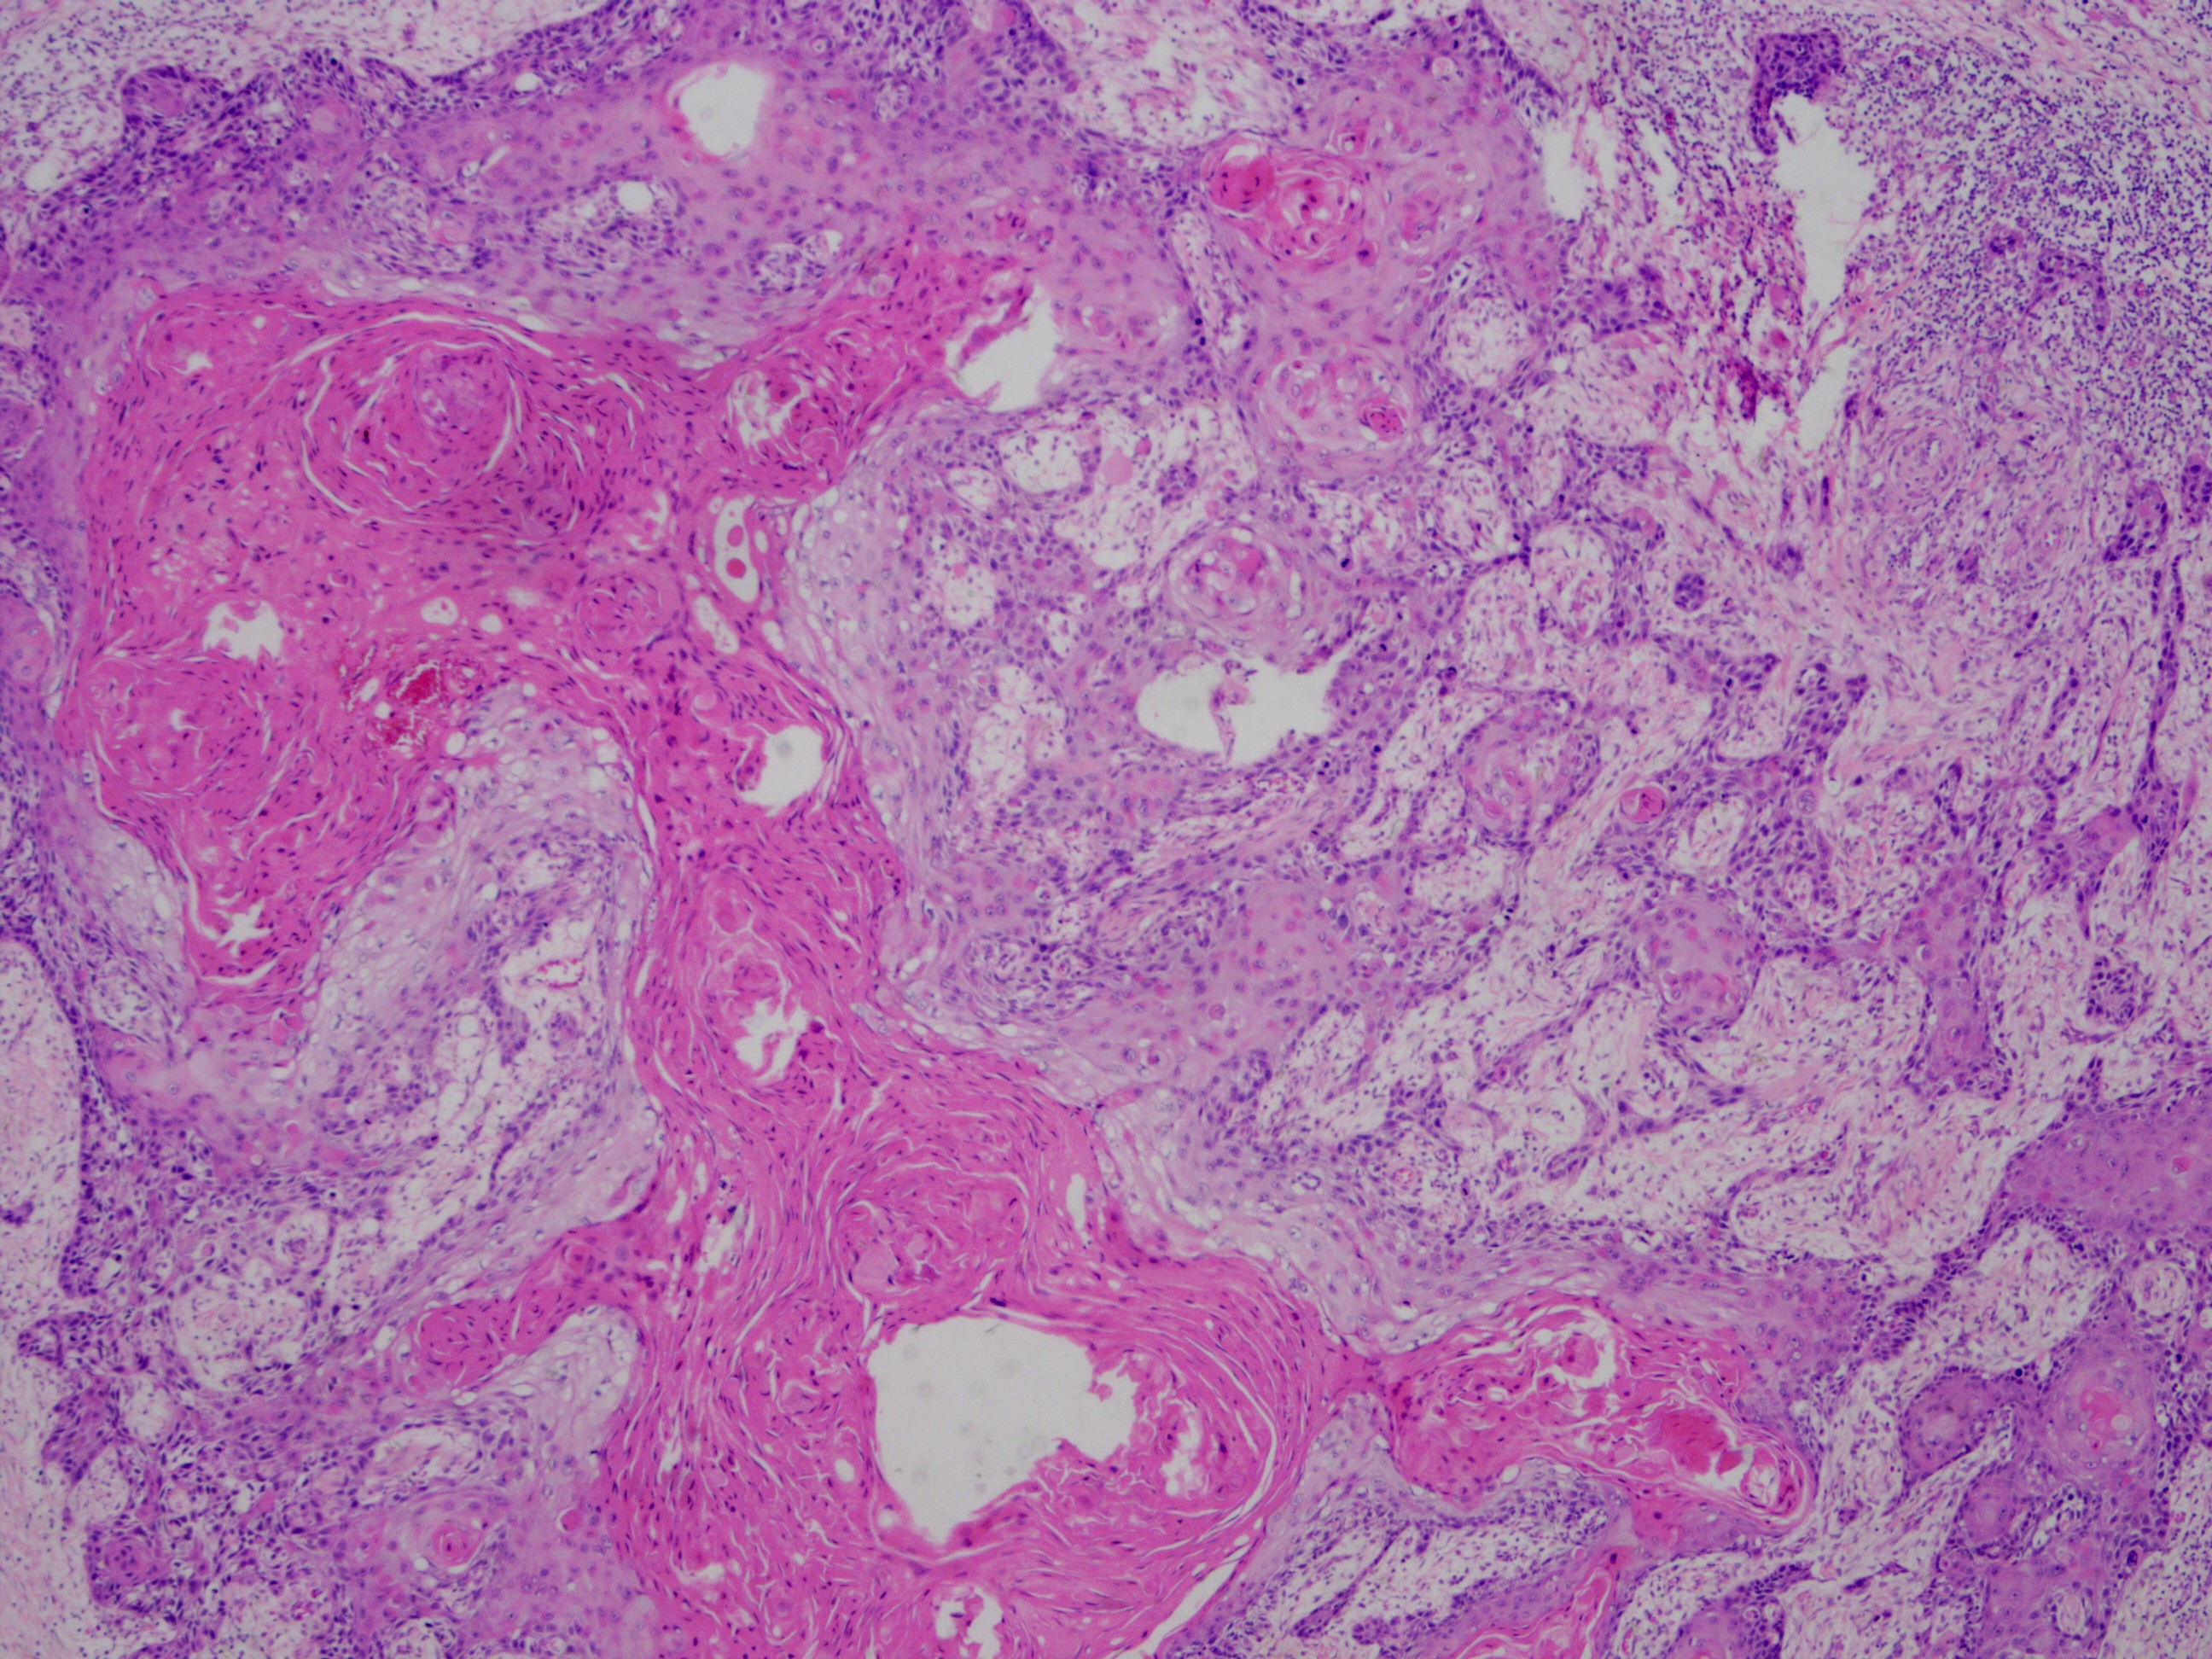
(H&E, original magnification ×40)
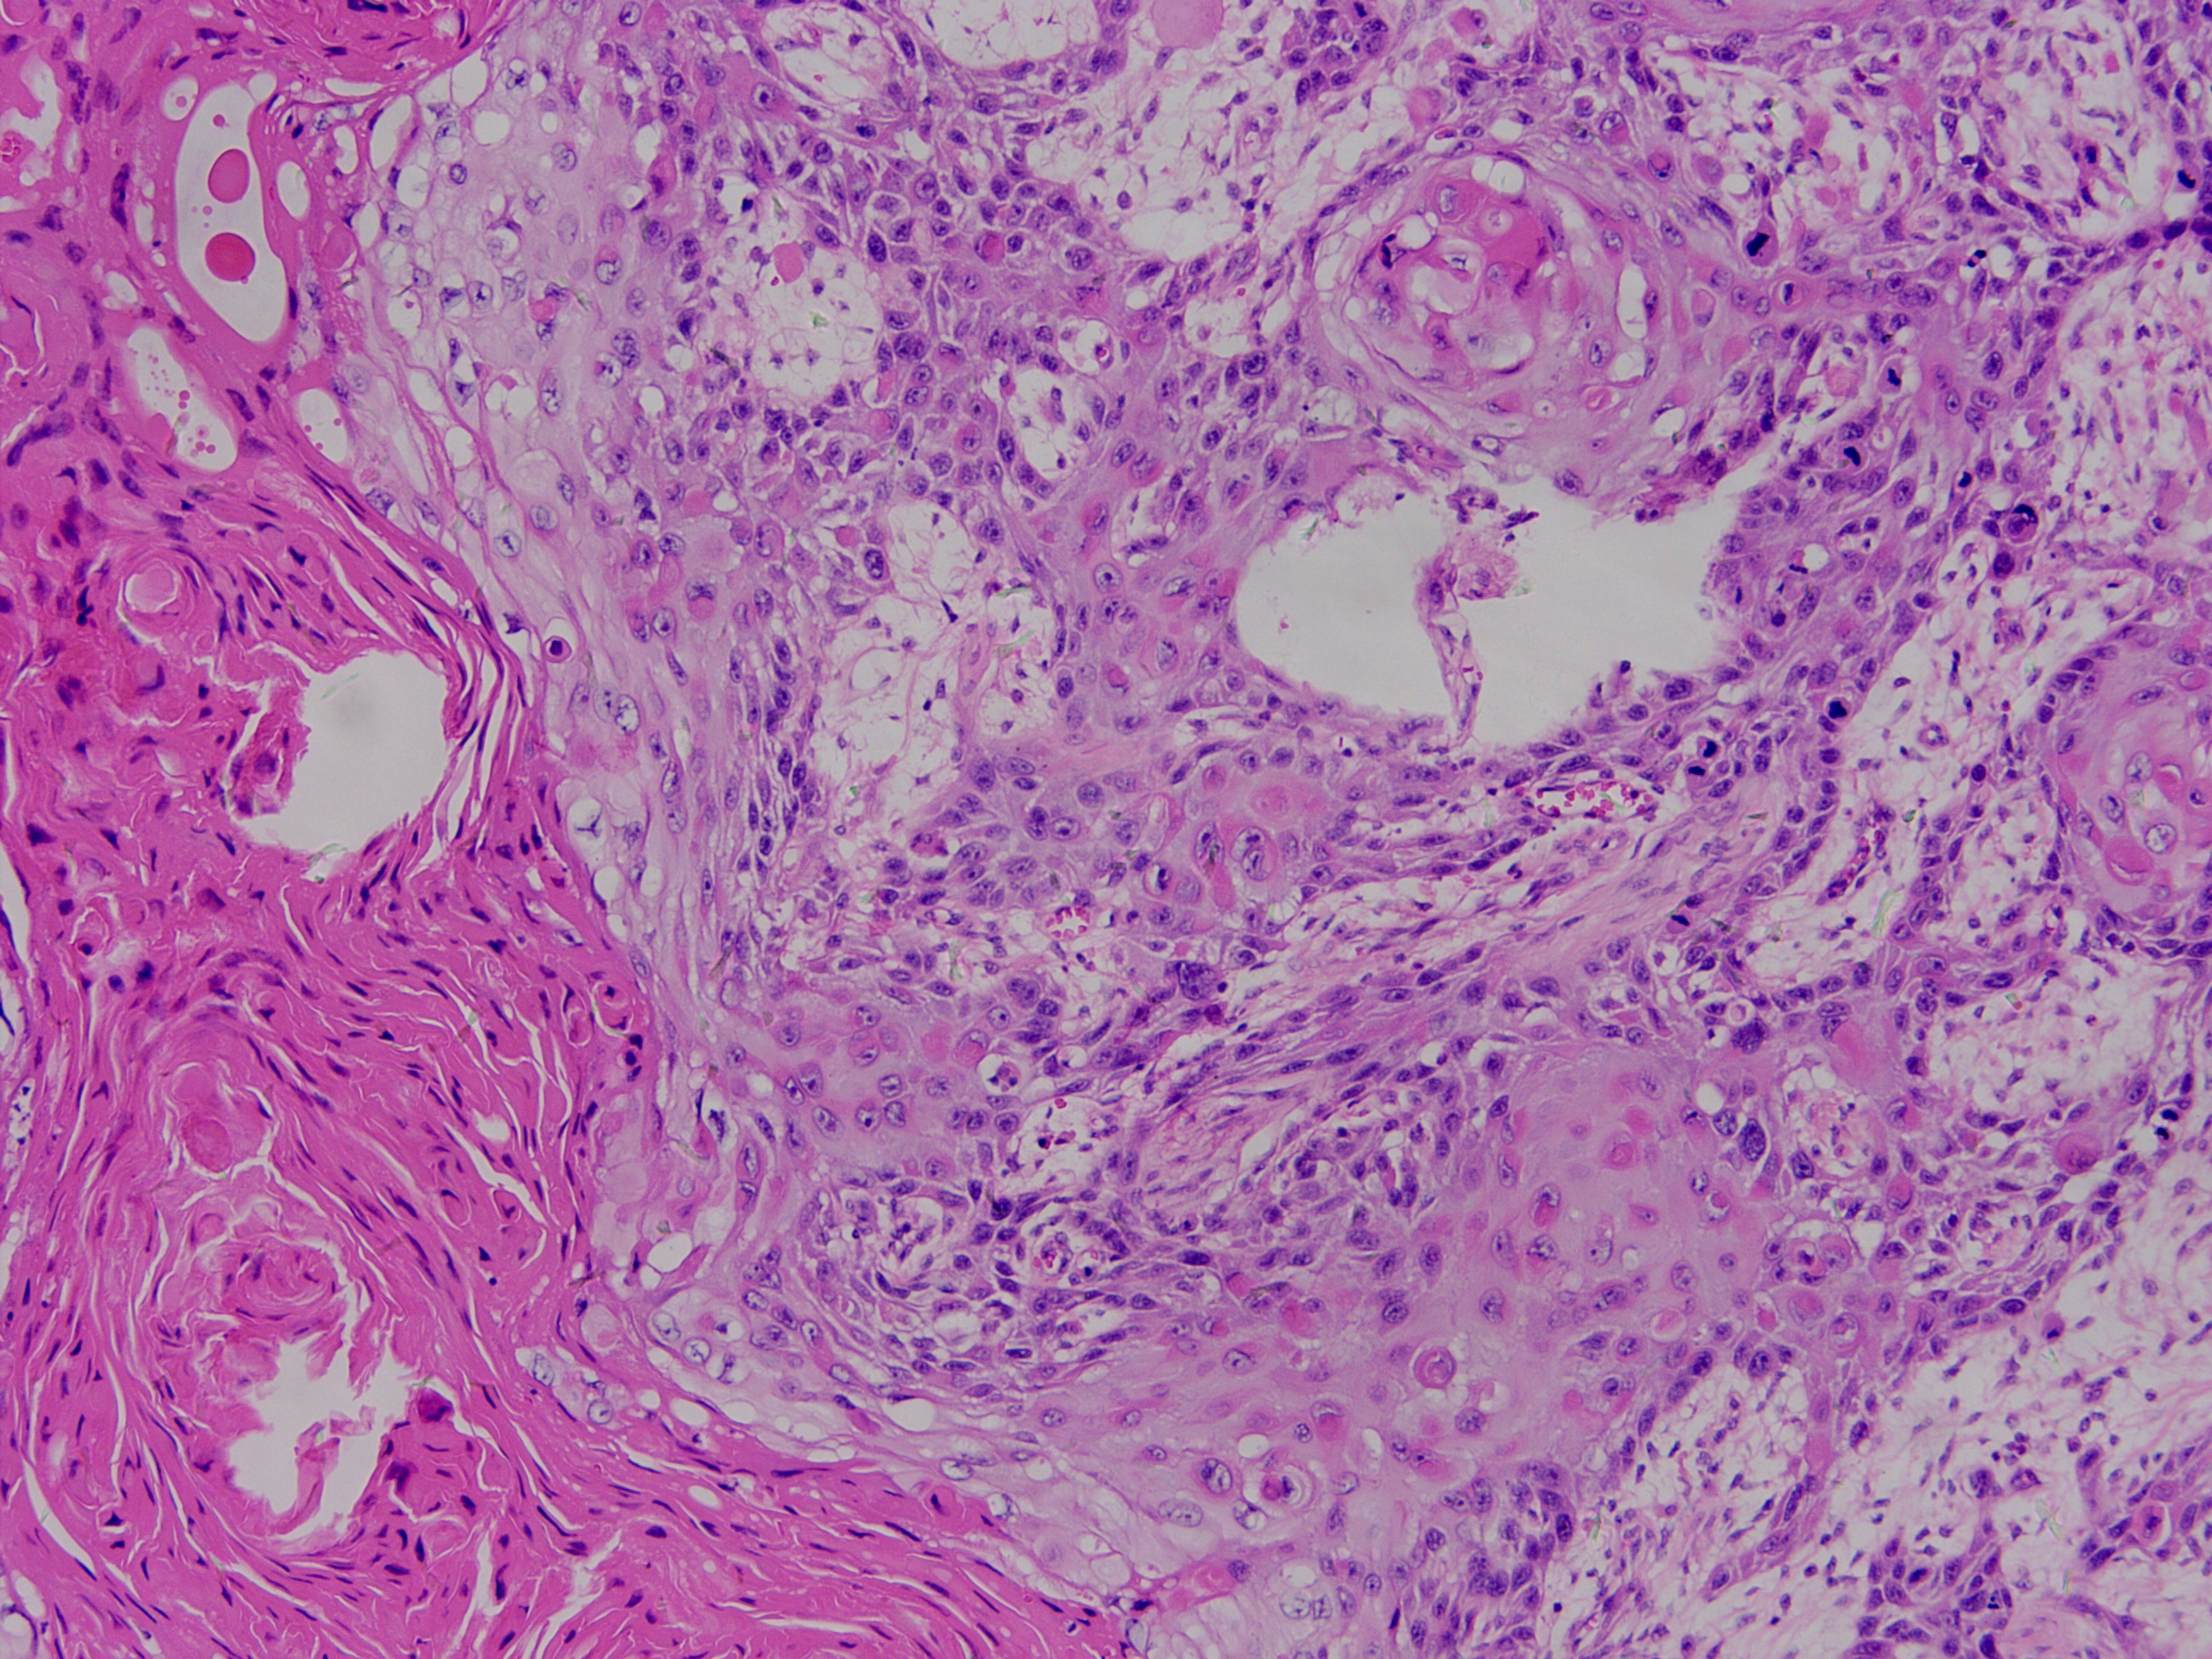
(H&E, original magnification ×100)
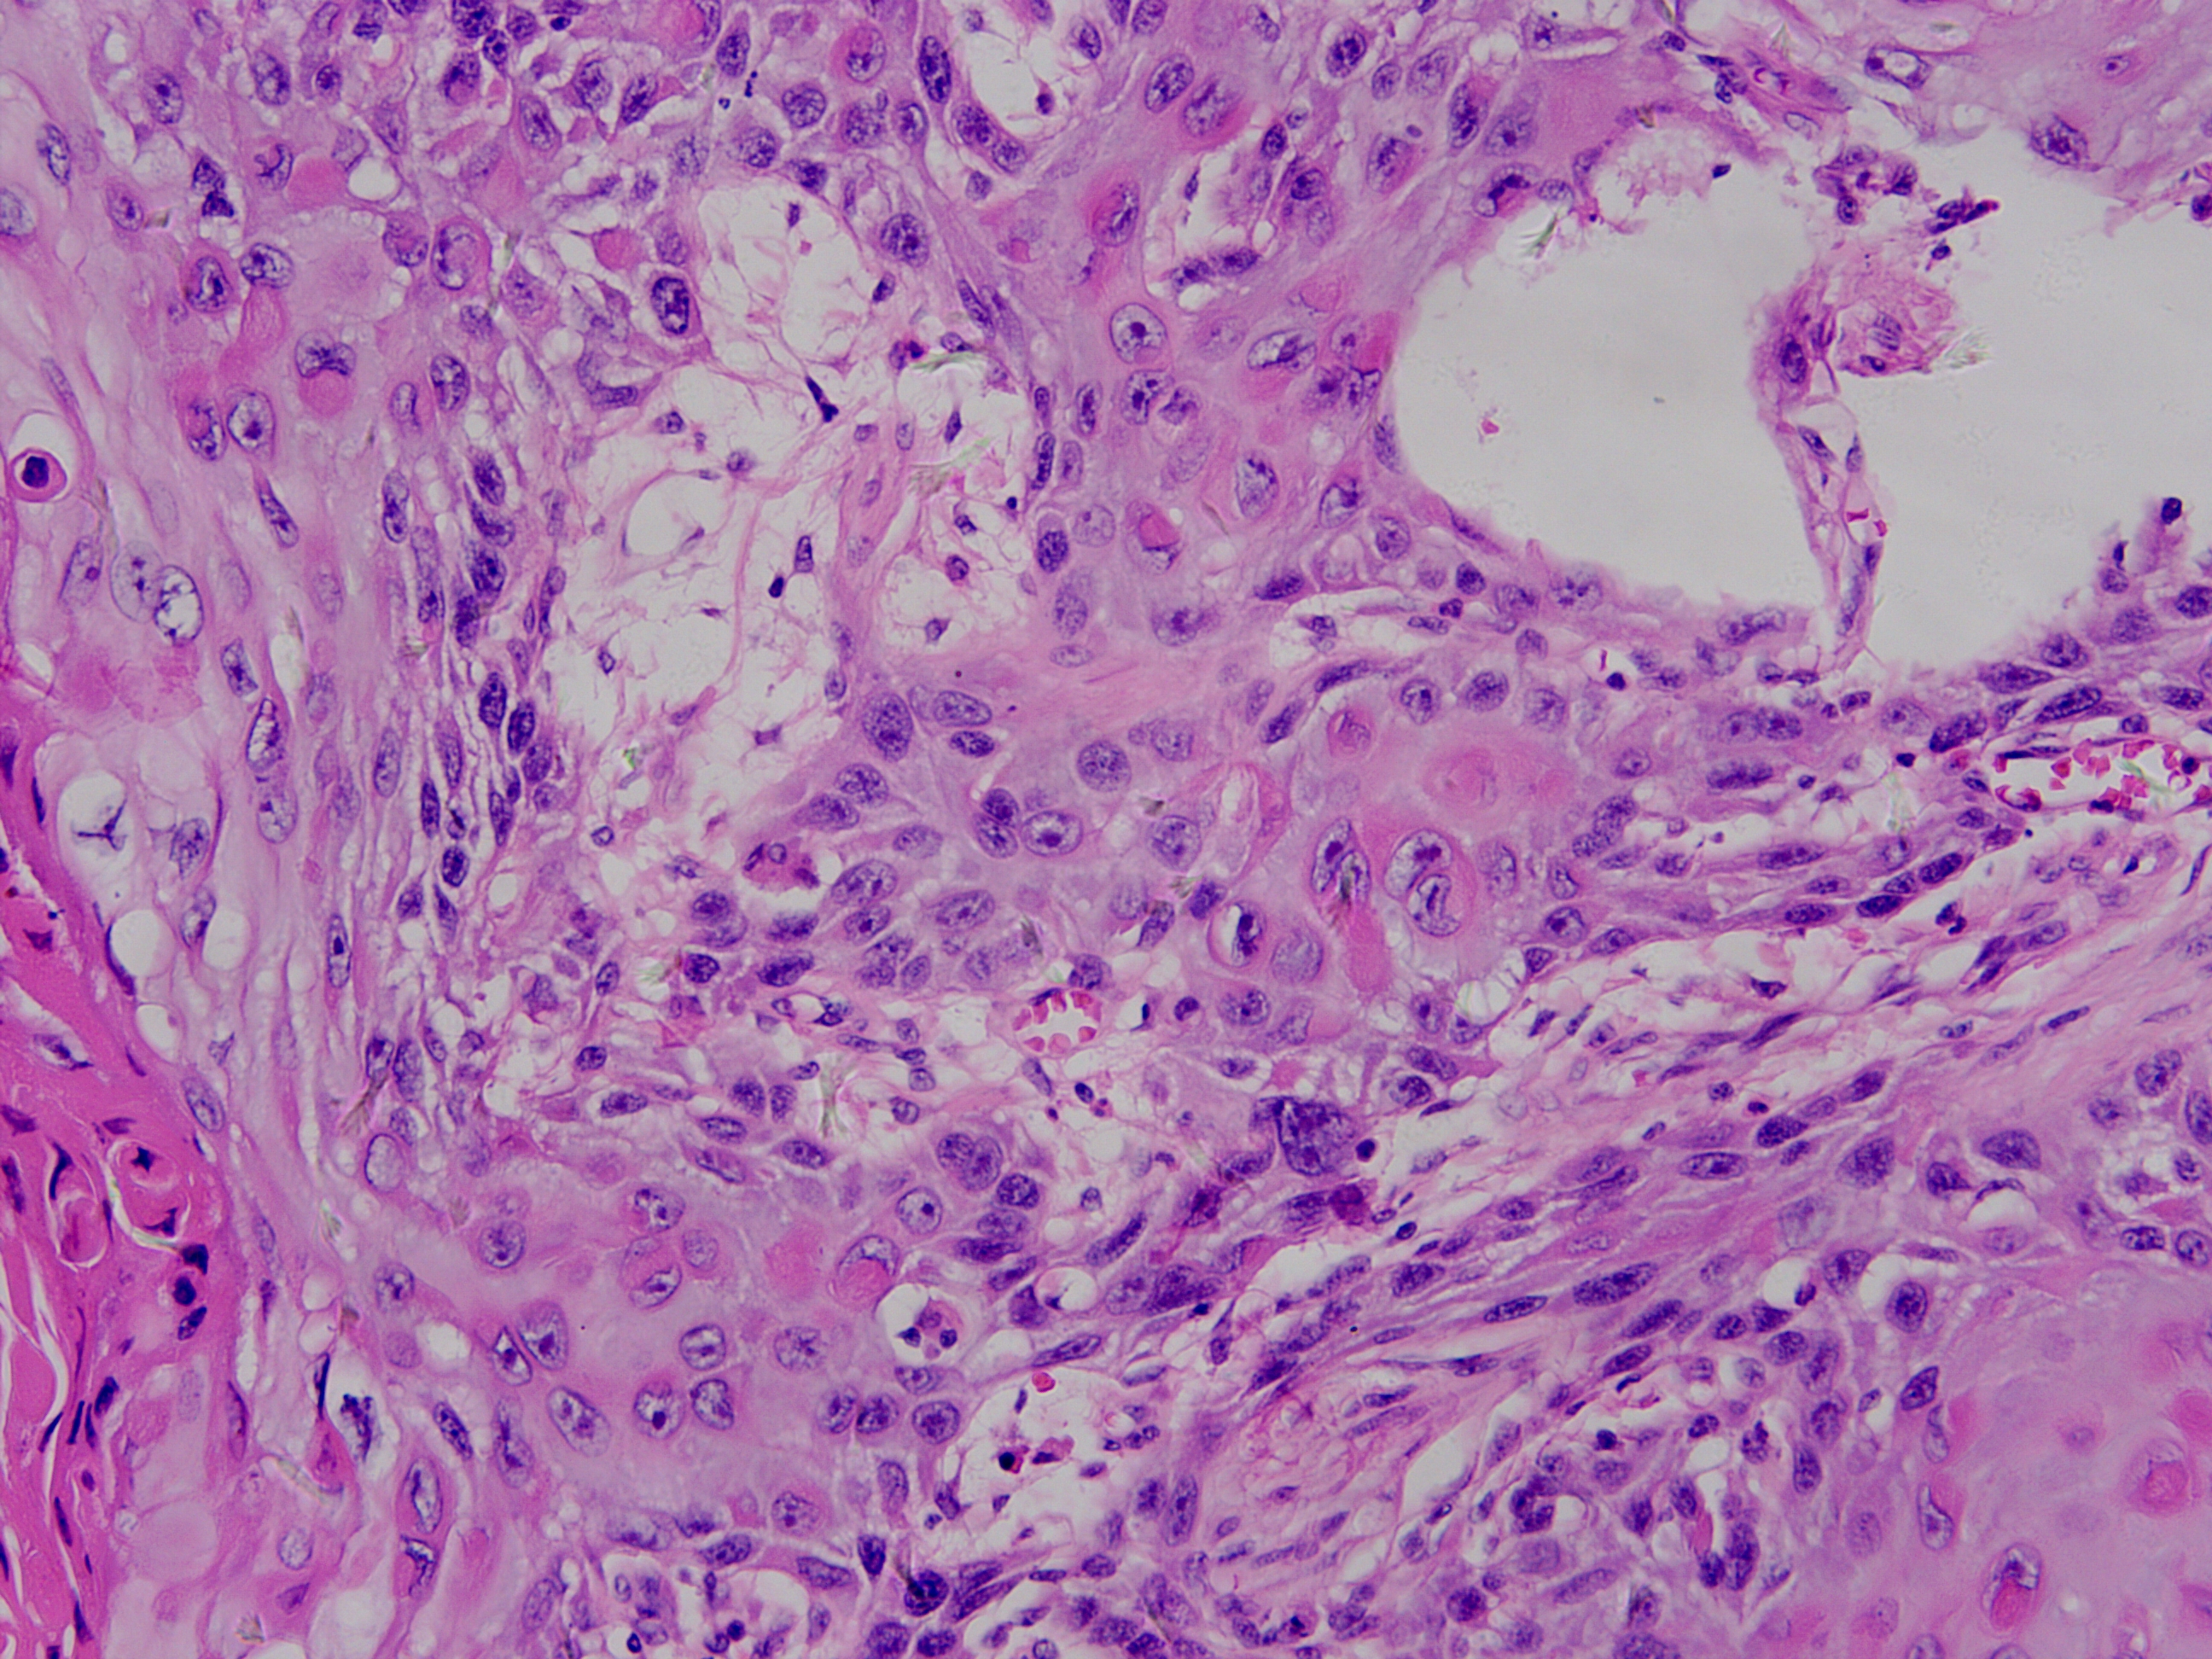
(H&E, original magnification ×200)
Paraffin section from the tongue, H&E: three views of one area from the core of the tumor.
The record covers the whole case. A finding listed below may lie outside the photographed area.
The patient's tumor was reported as moderately differentiated oral squamous cell carcinoma. No evidence of perineural invasion, vascular invasion or regional lymph node metastasis is recorded. The surgical margin was clear of tumor.